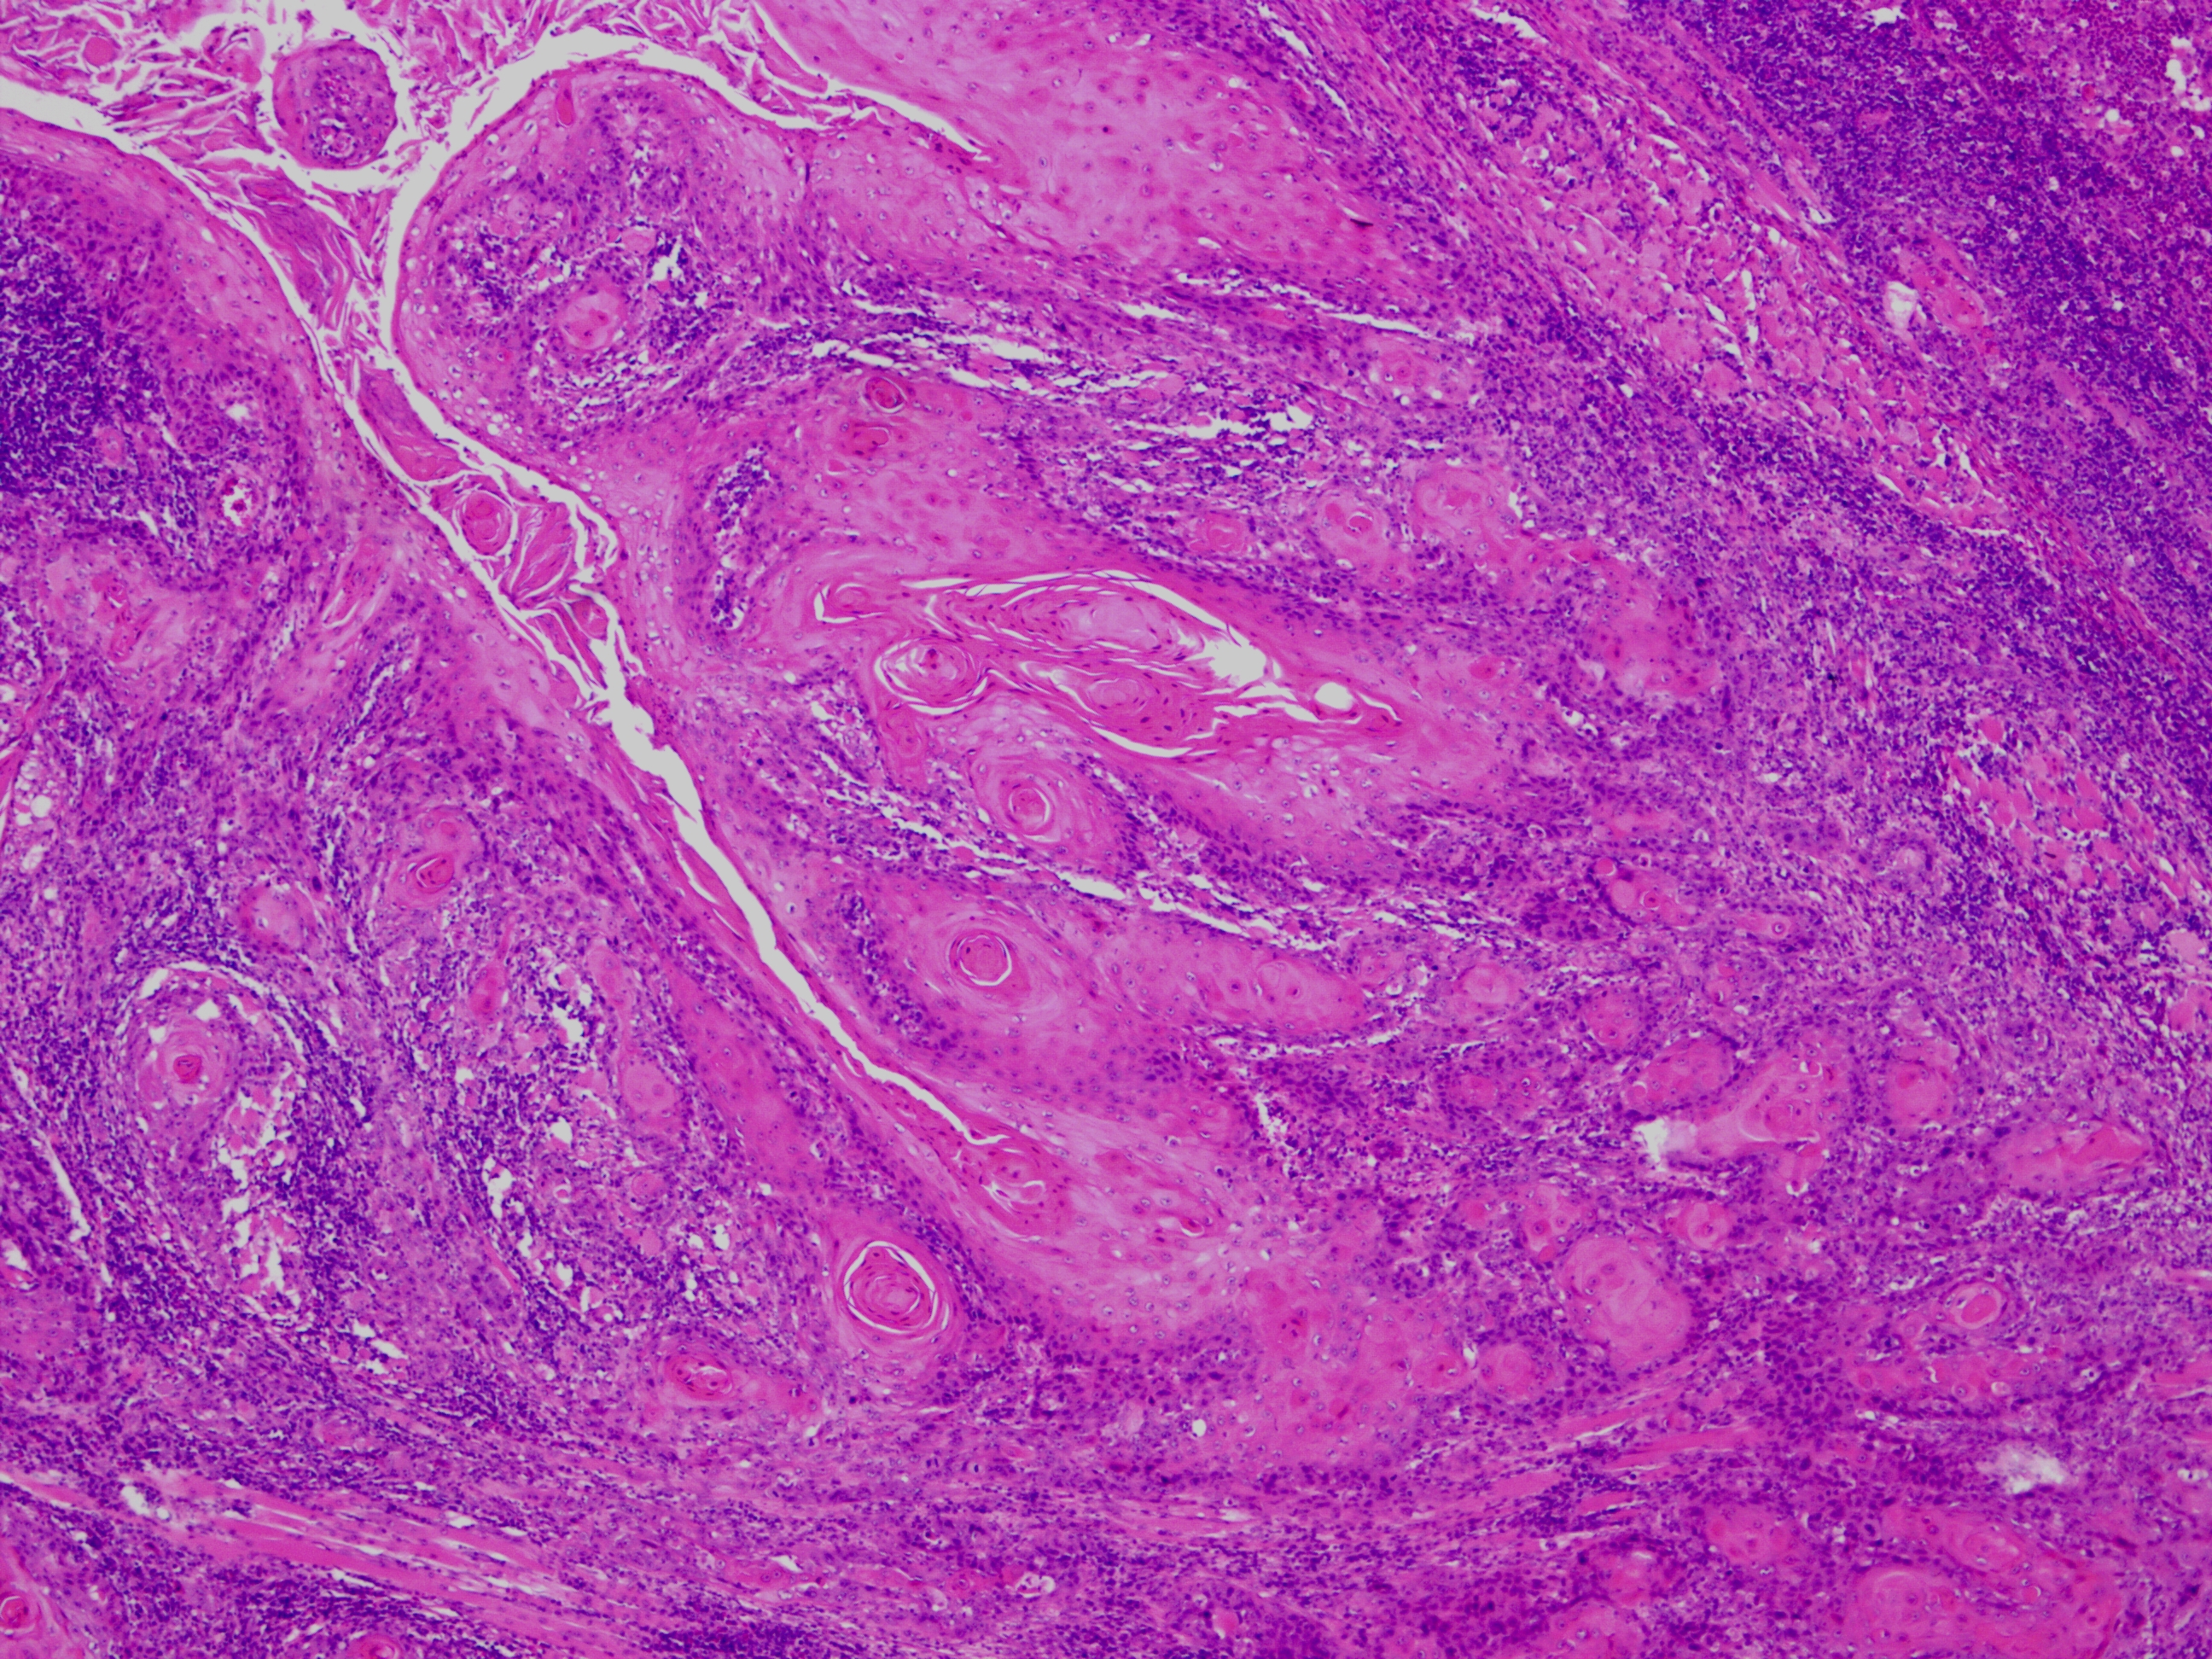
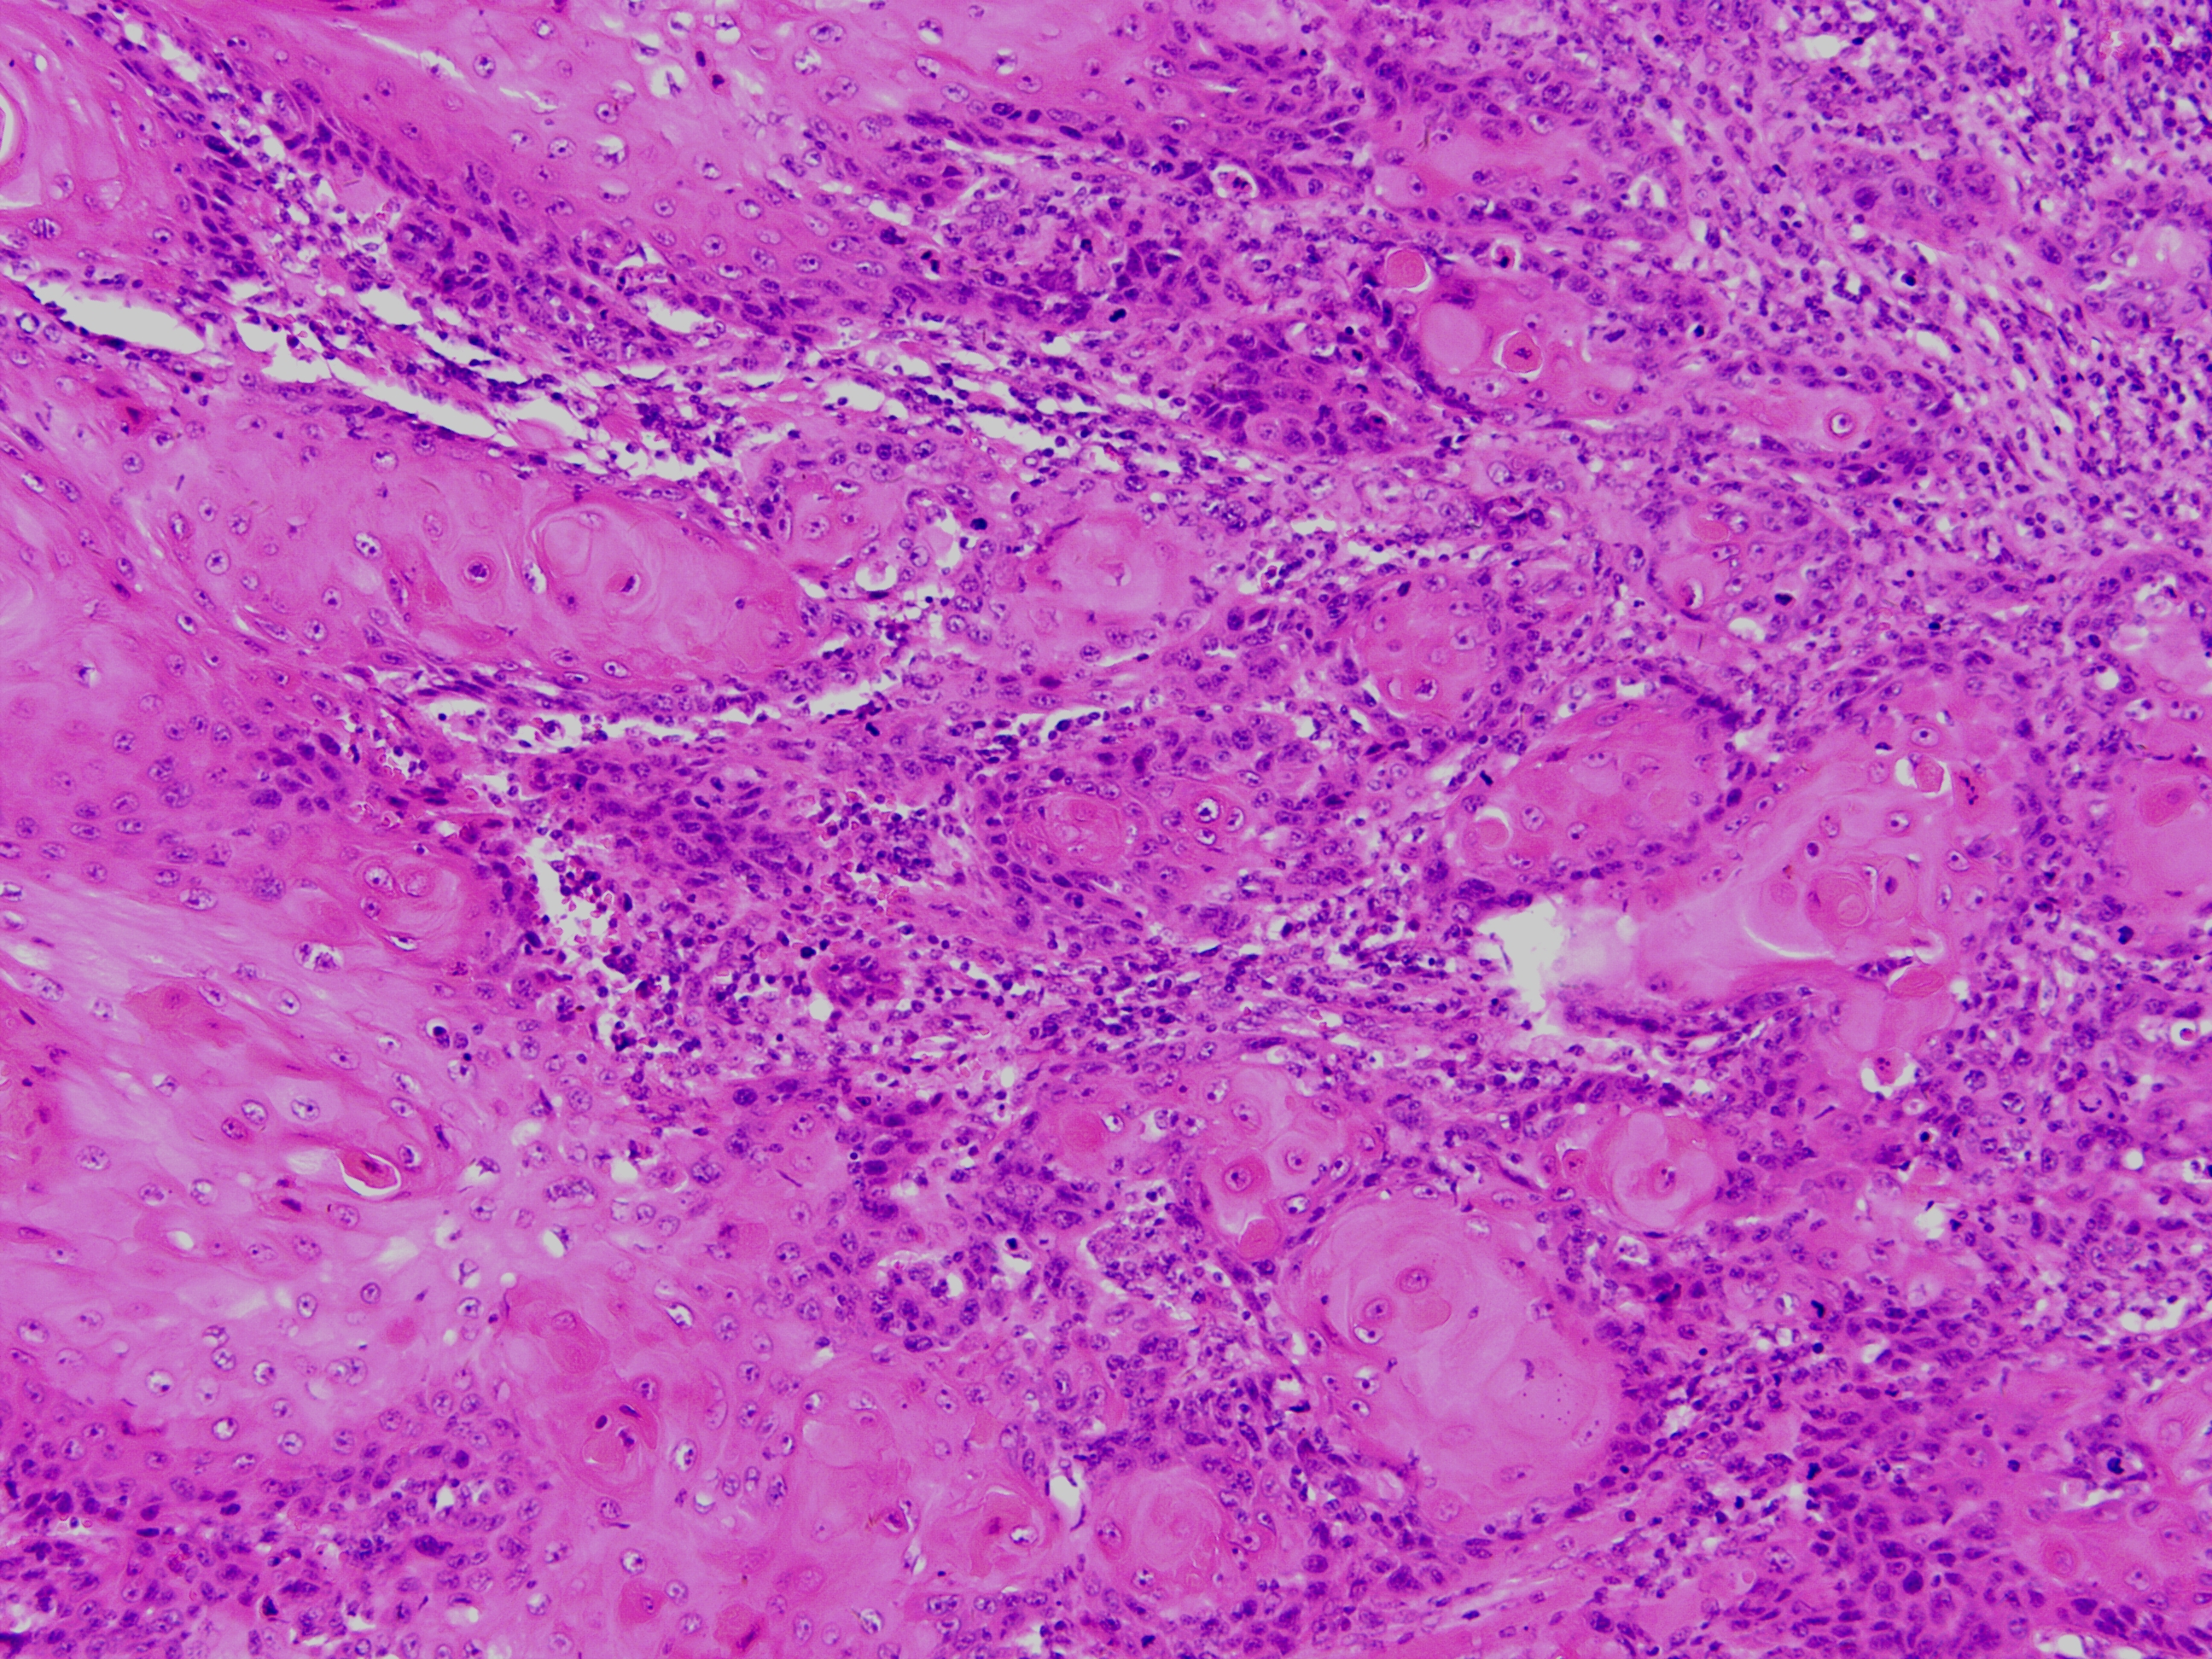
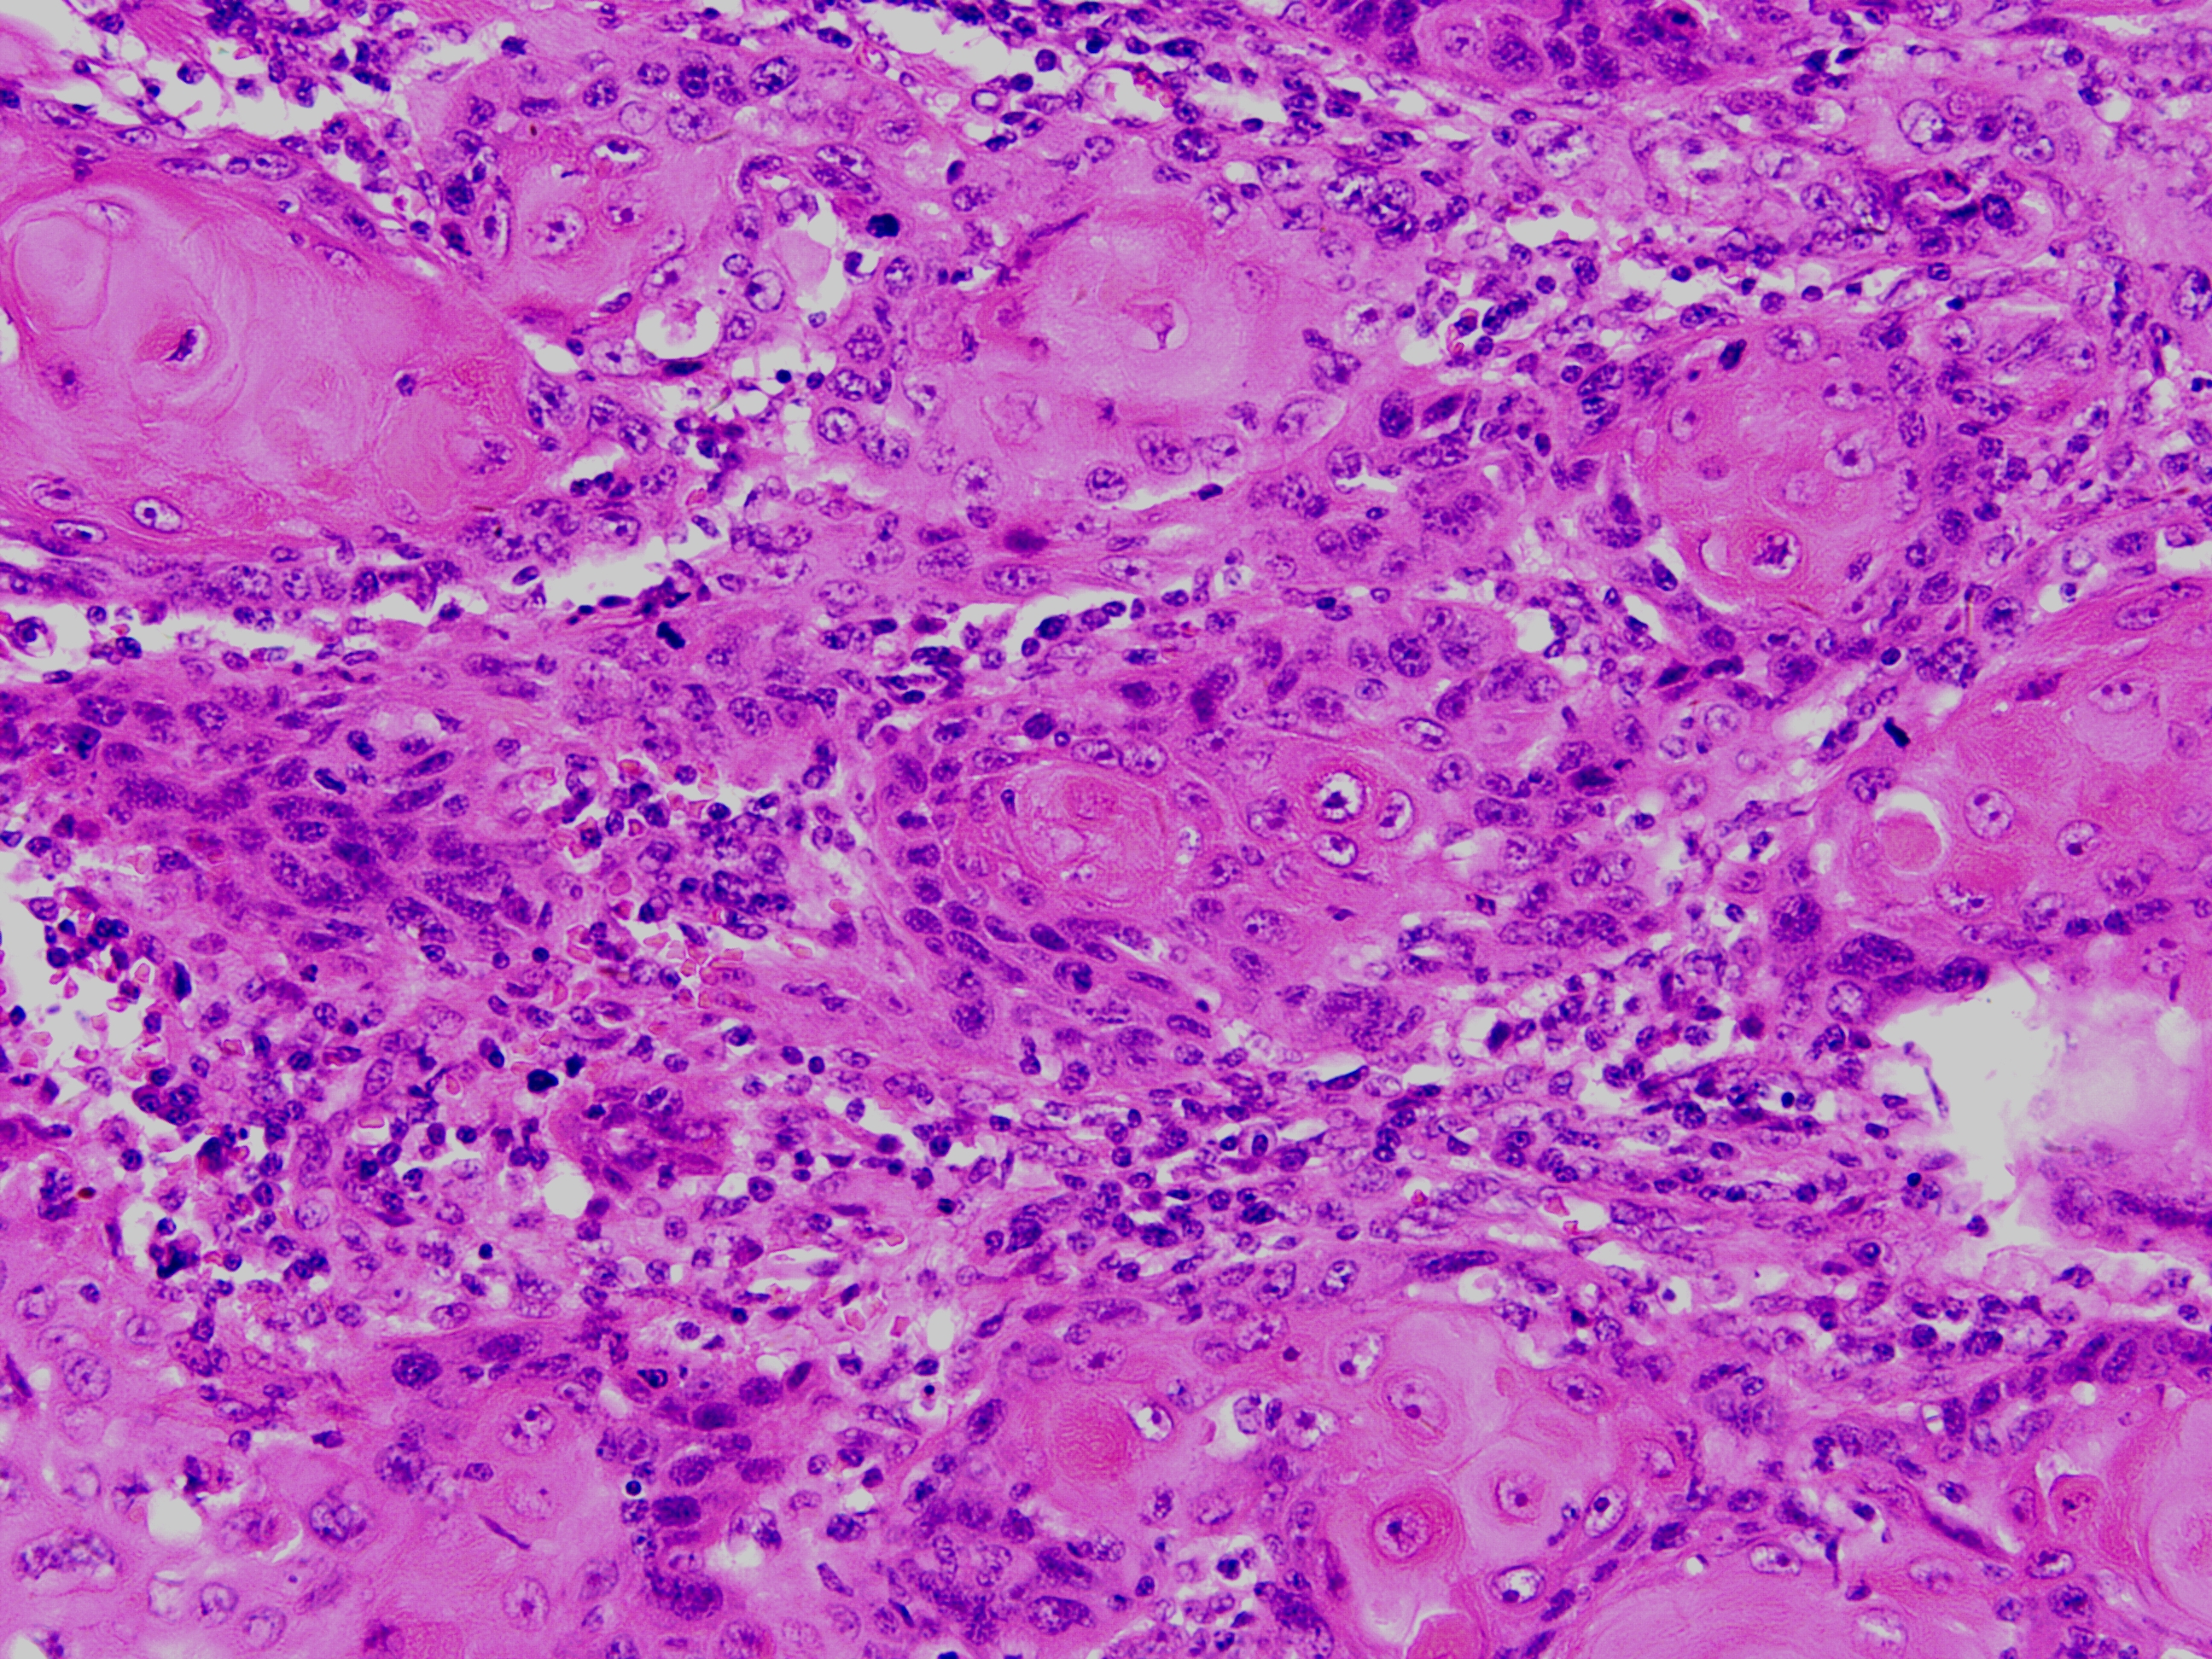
Light microscopy, hematoxylin and eosin stain, tissue from the tongue. In view is the tumor core at ×40, ×100 and ×200, in that order.
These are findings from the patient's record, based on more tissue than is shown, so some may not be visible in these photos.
The patient's tumor was reported as moderately differentiated squamous cell carcinoma of the tongue. The patient's record lists lymph node metastasis. The record does not list vascular invasion or perineural invasion. The resection margin was recorded as clear of tumor.